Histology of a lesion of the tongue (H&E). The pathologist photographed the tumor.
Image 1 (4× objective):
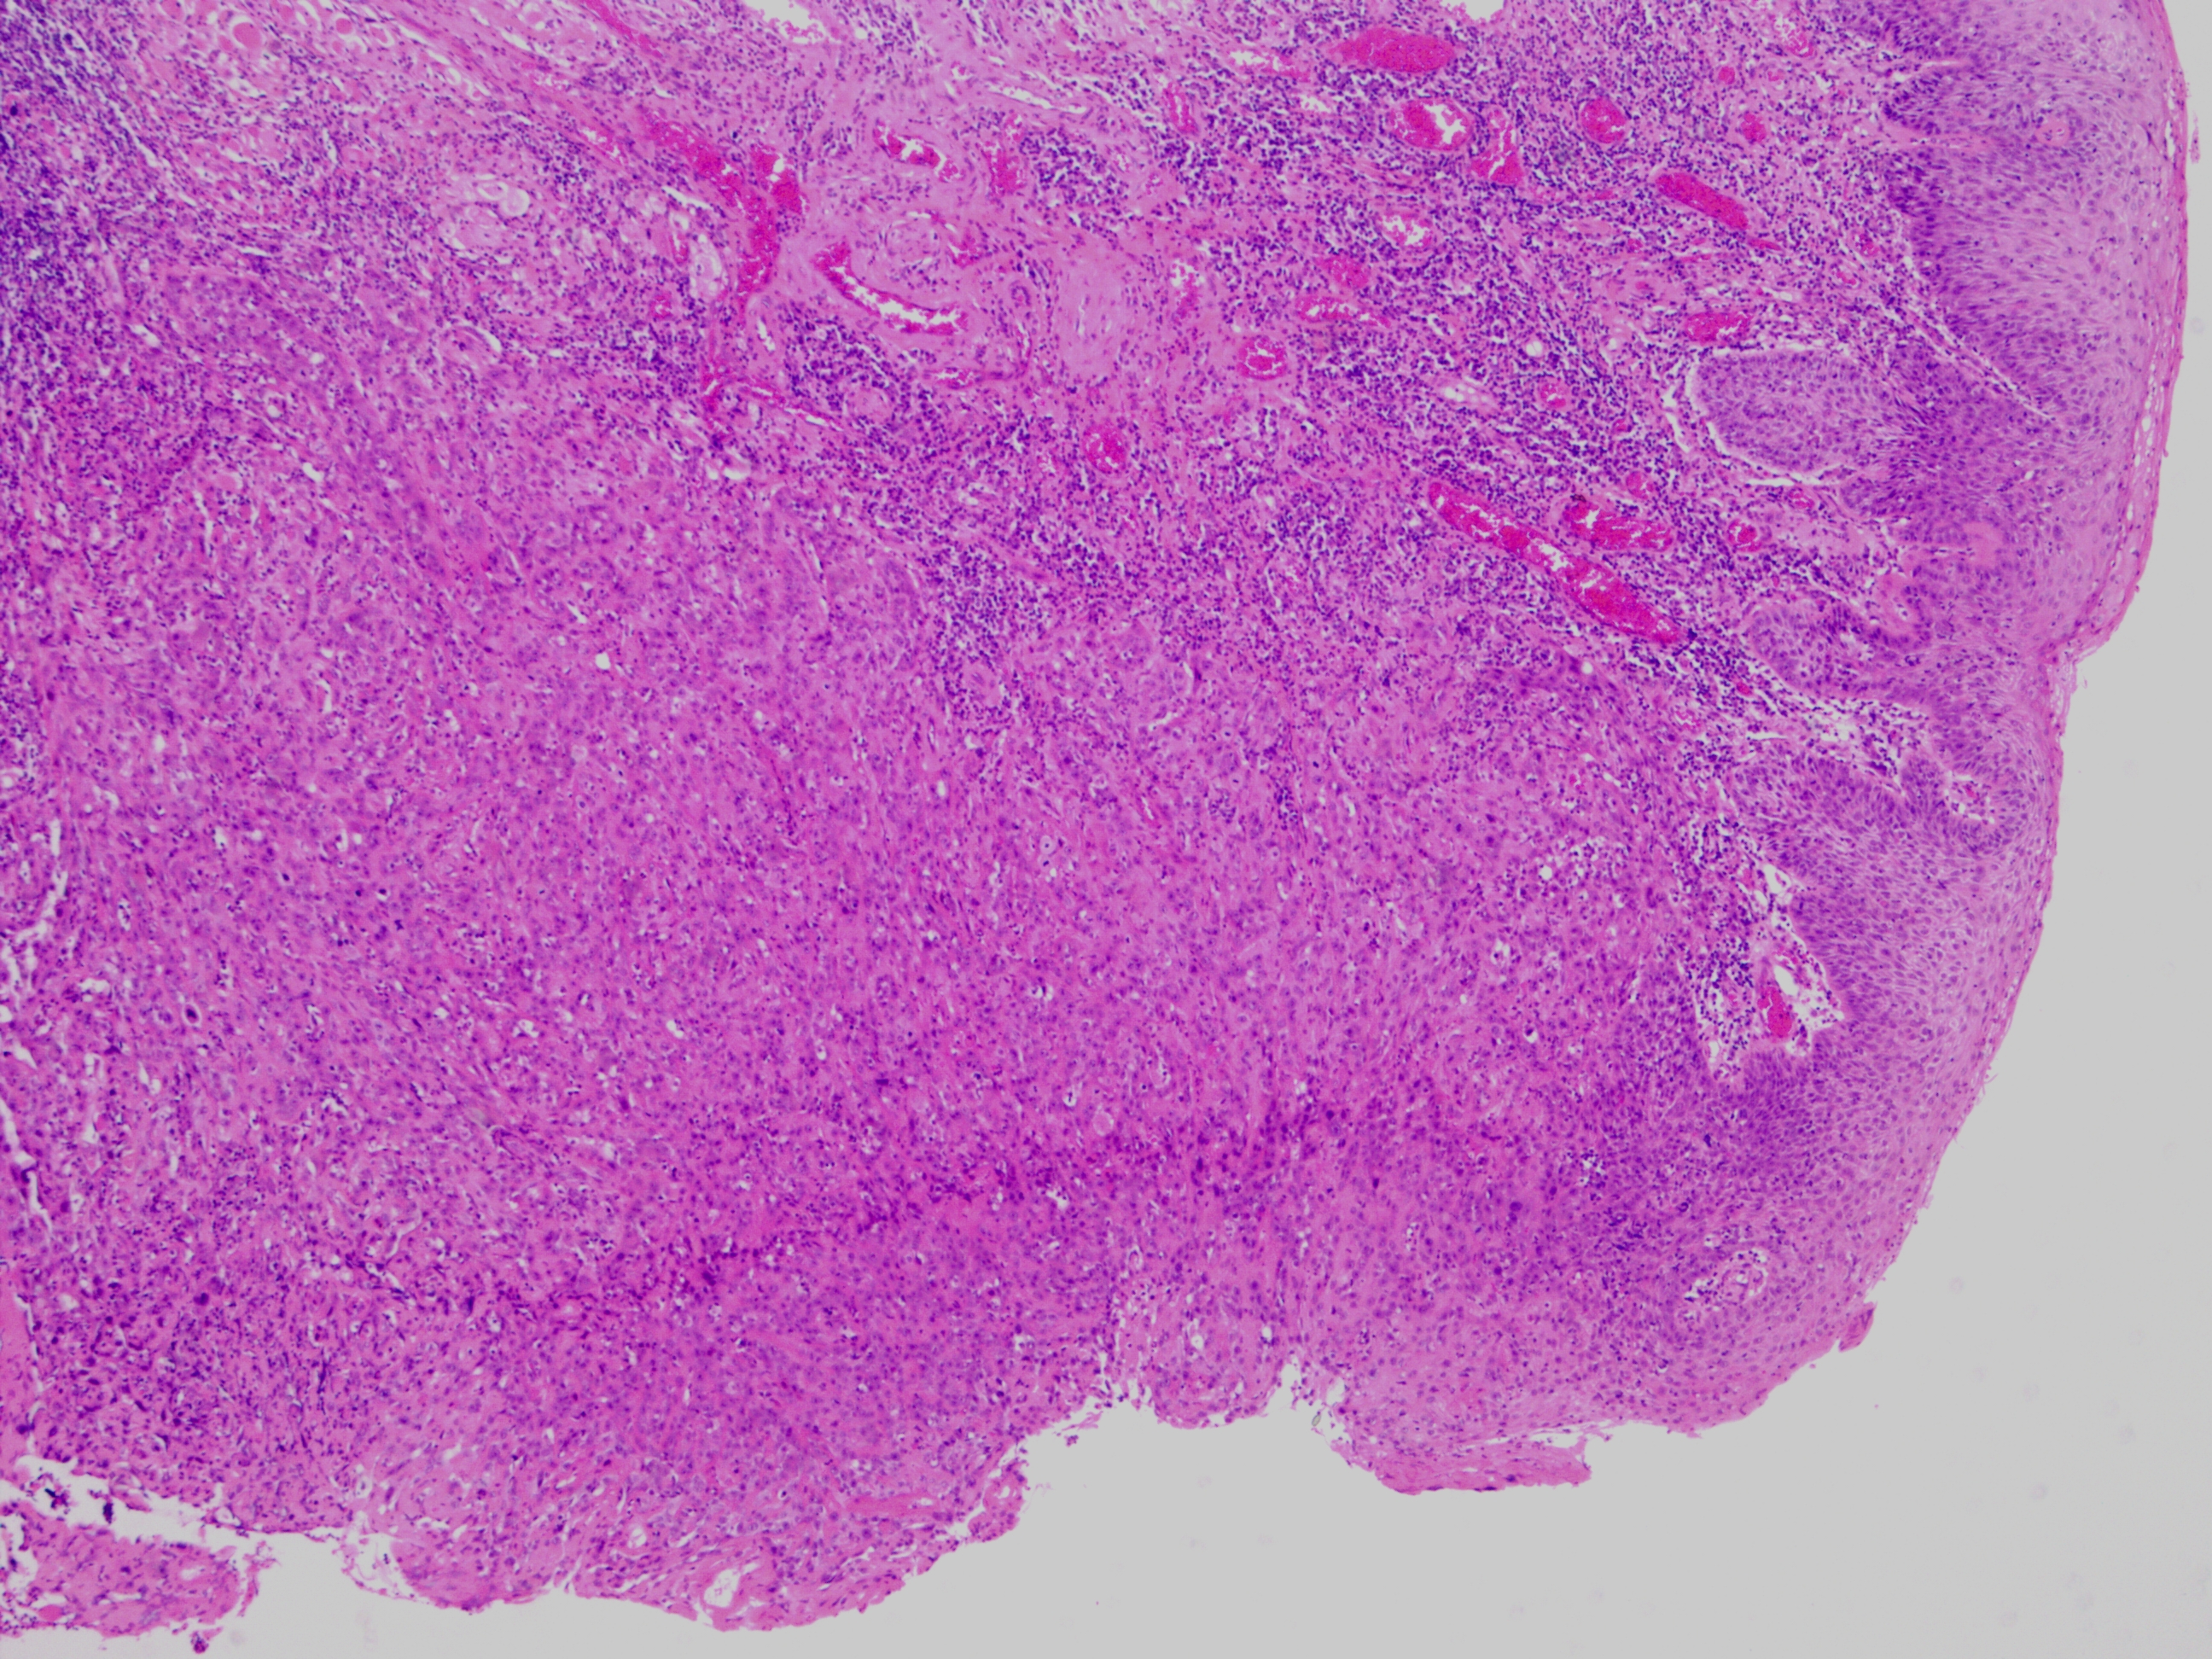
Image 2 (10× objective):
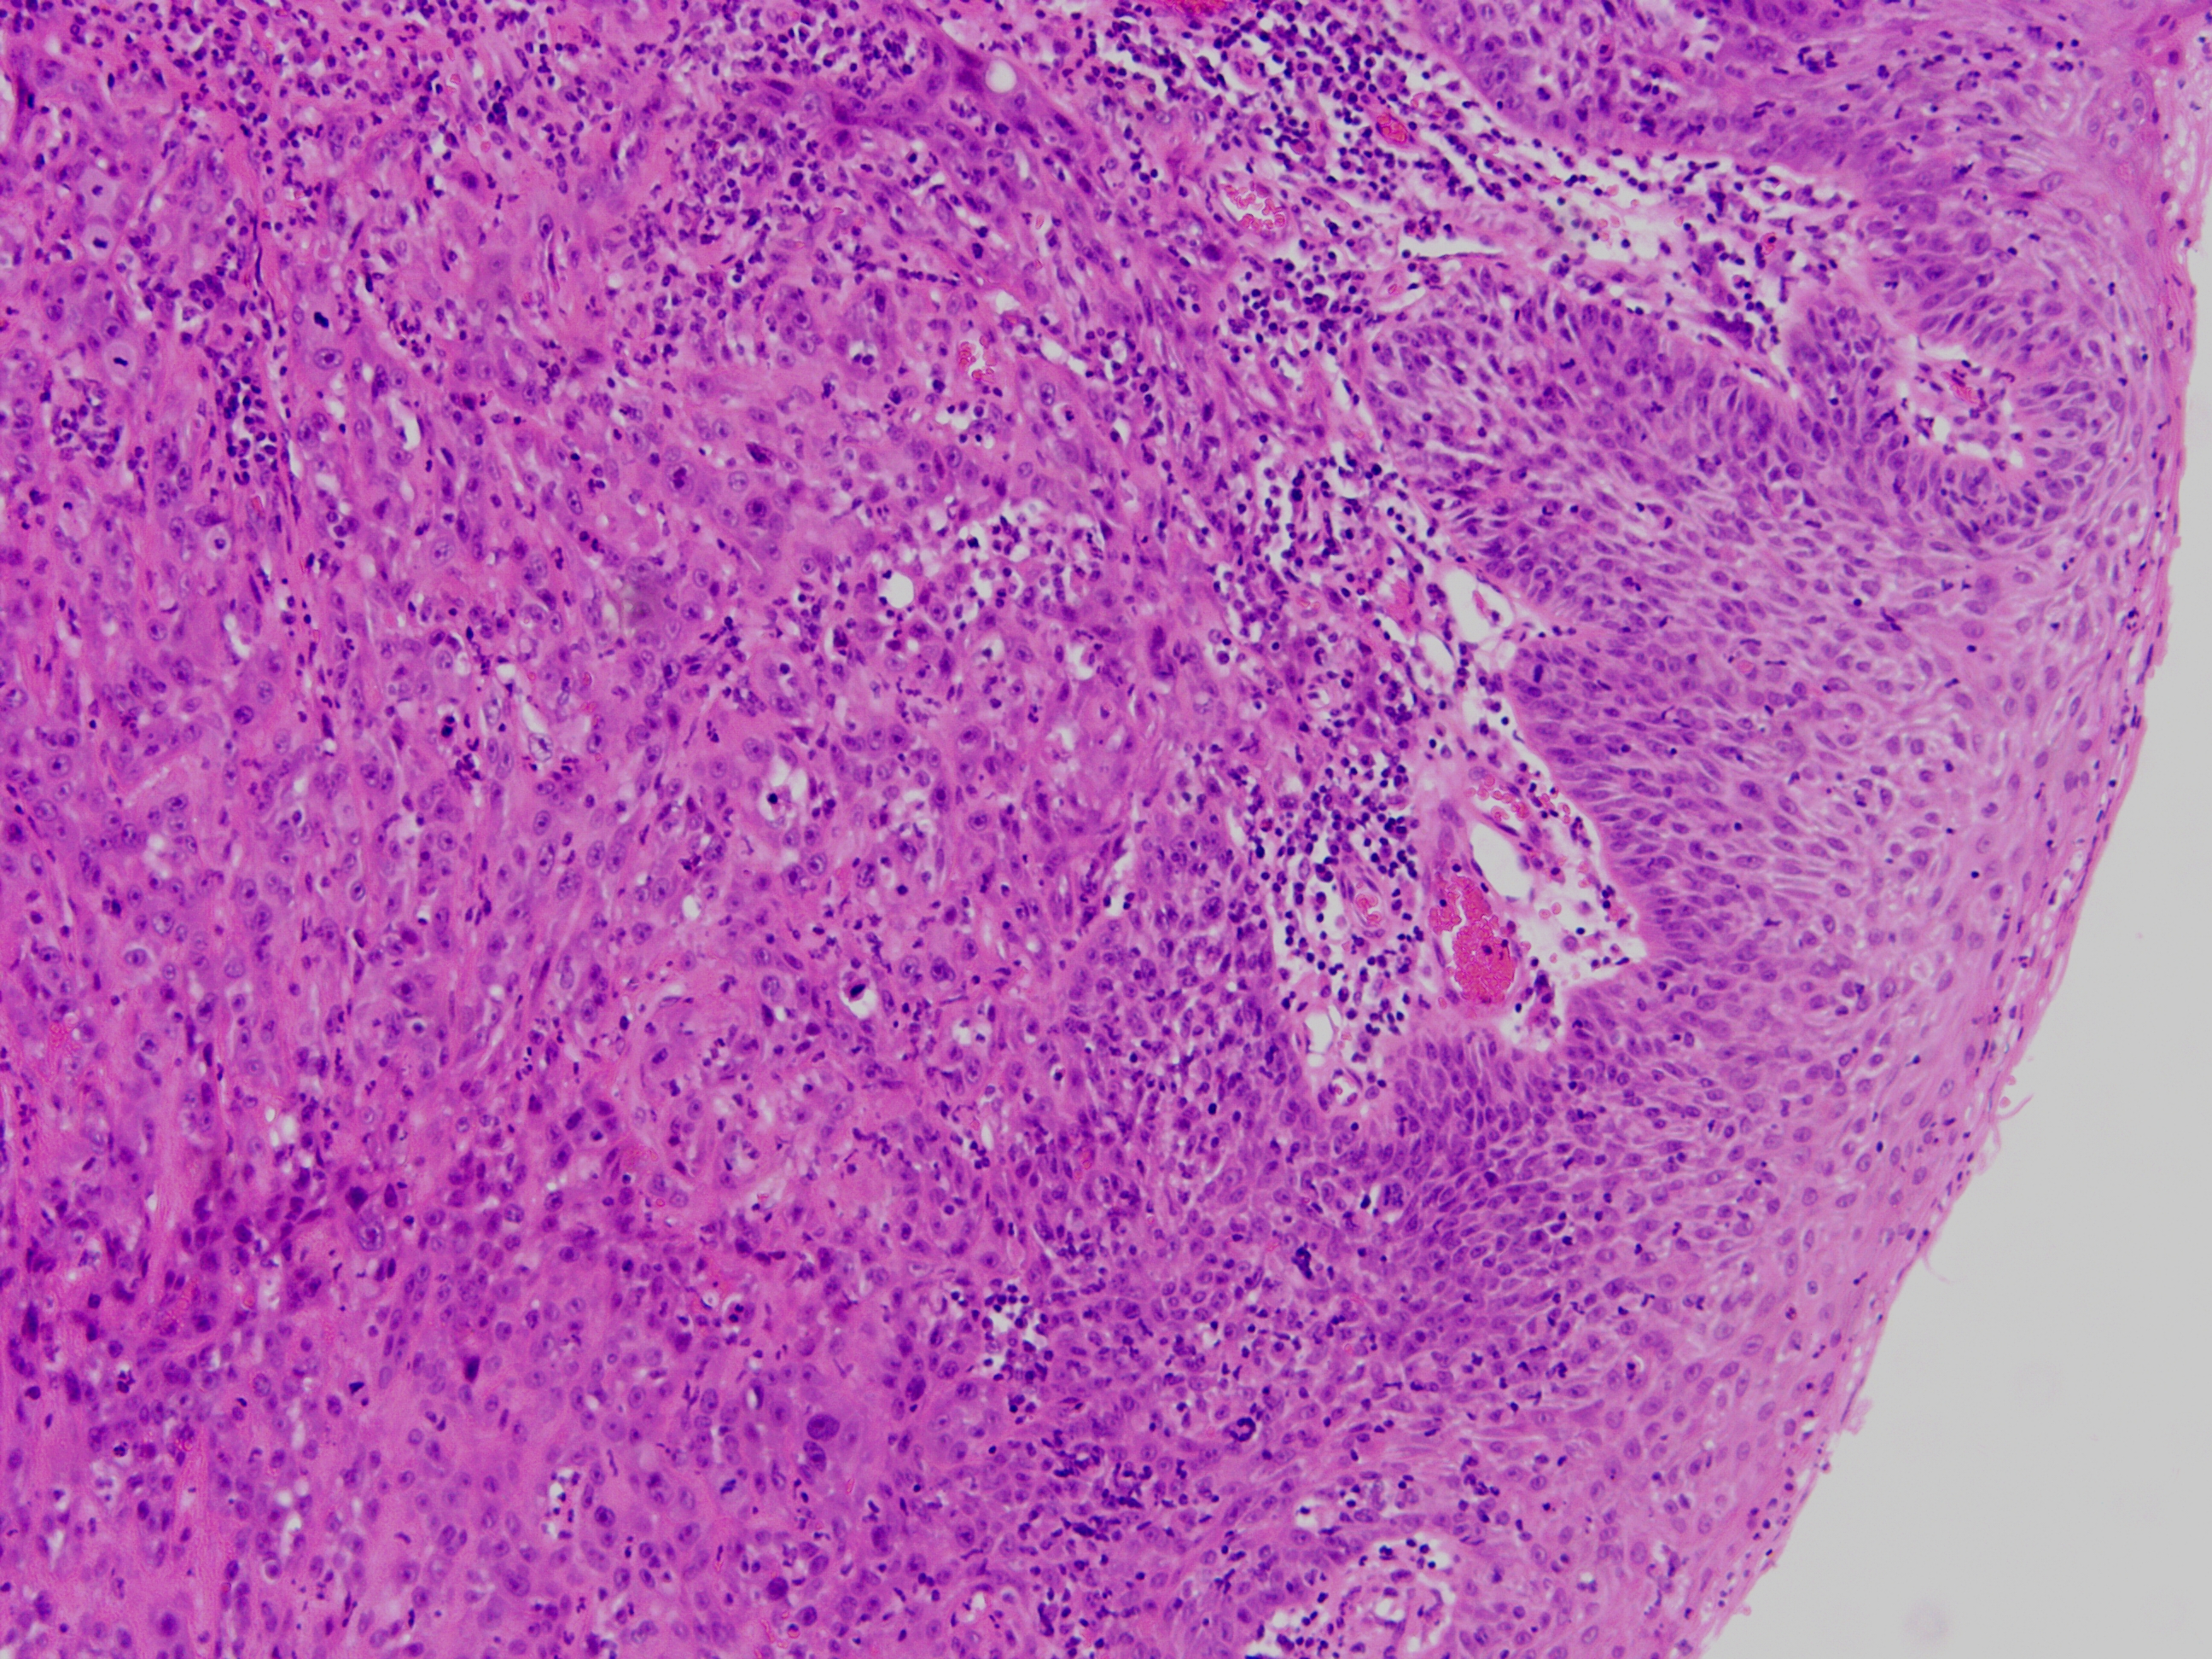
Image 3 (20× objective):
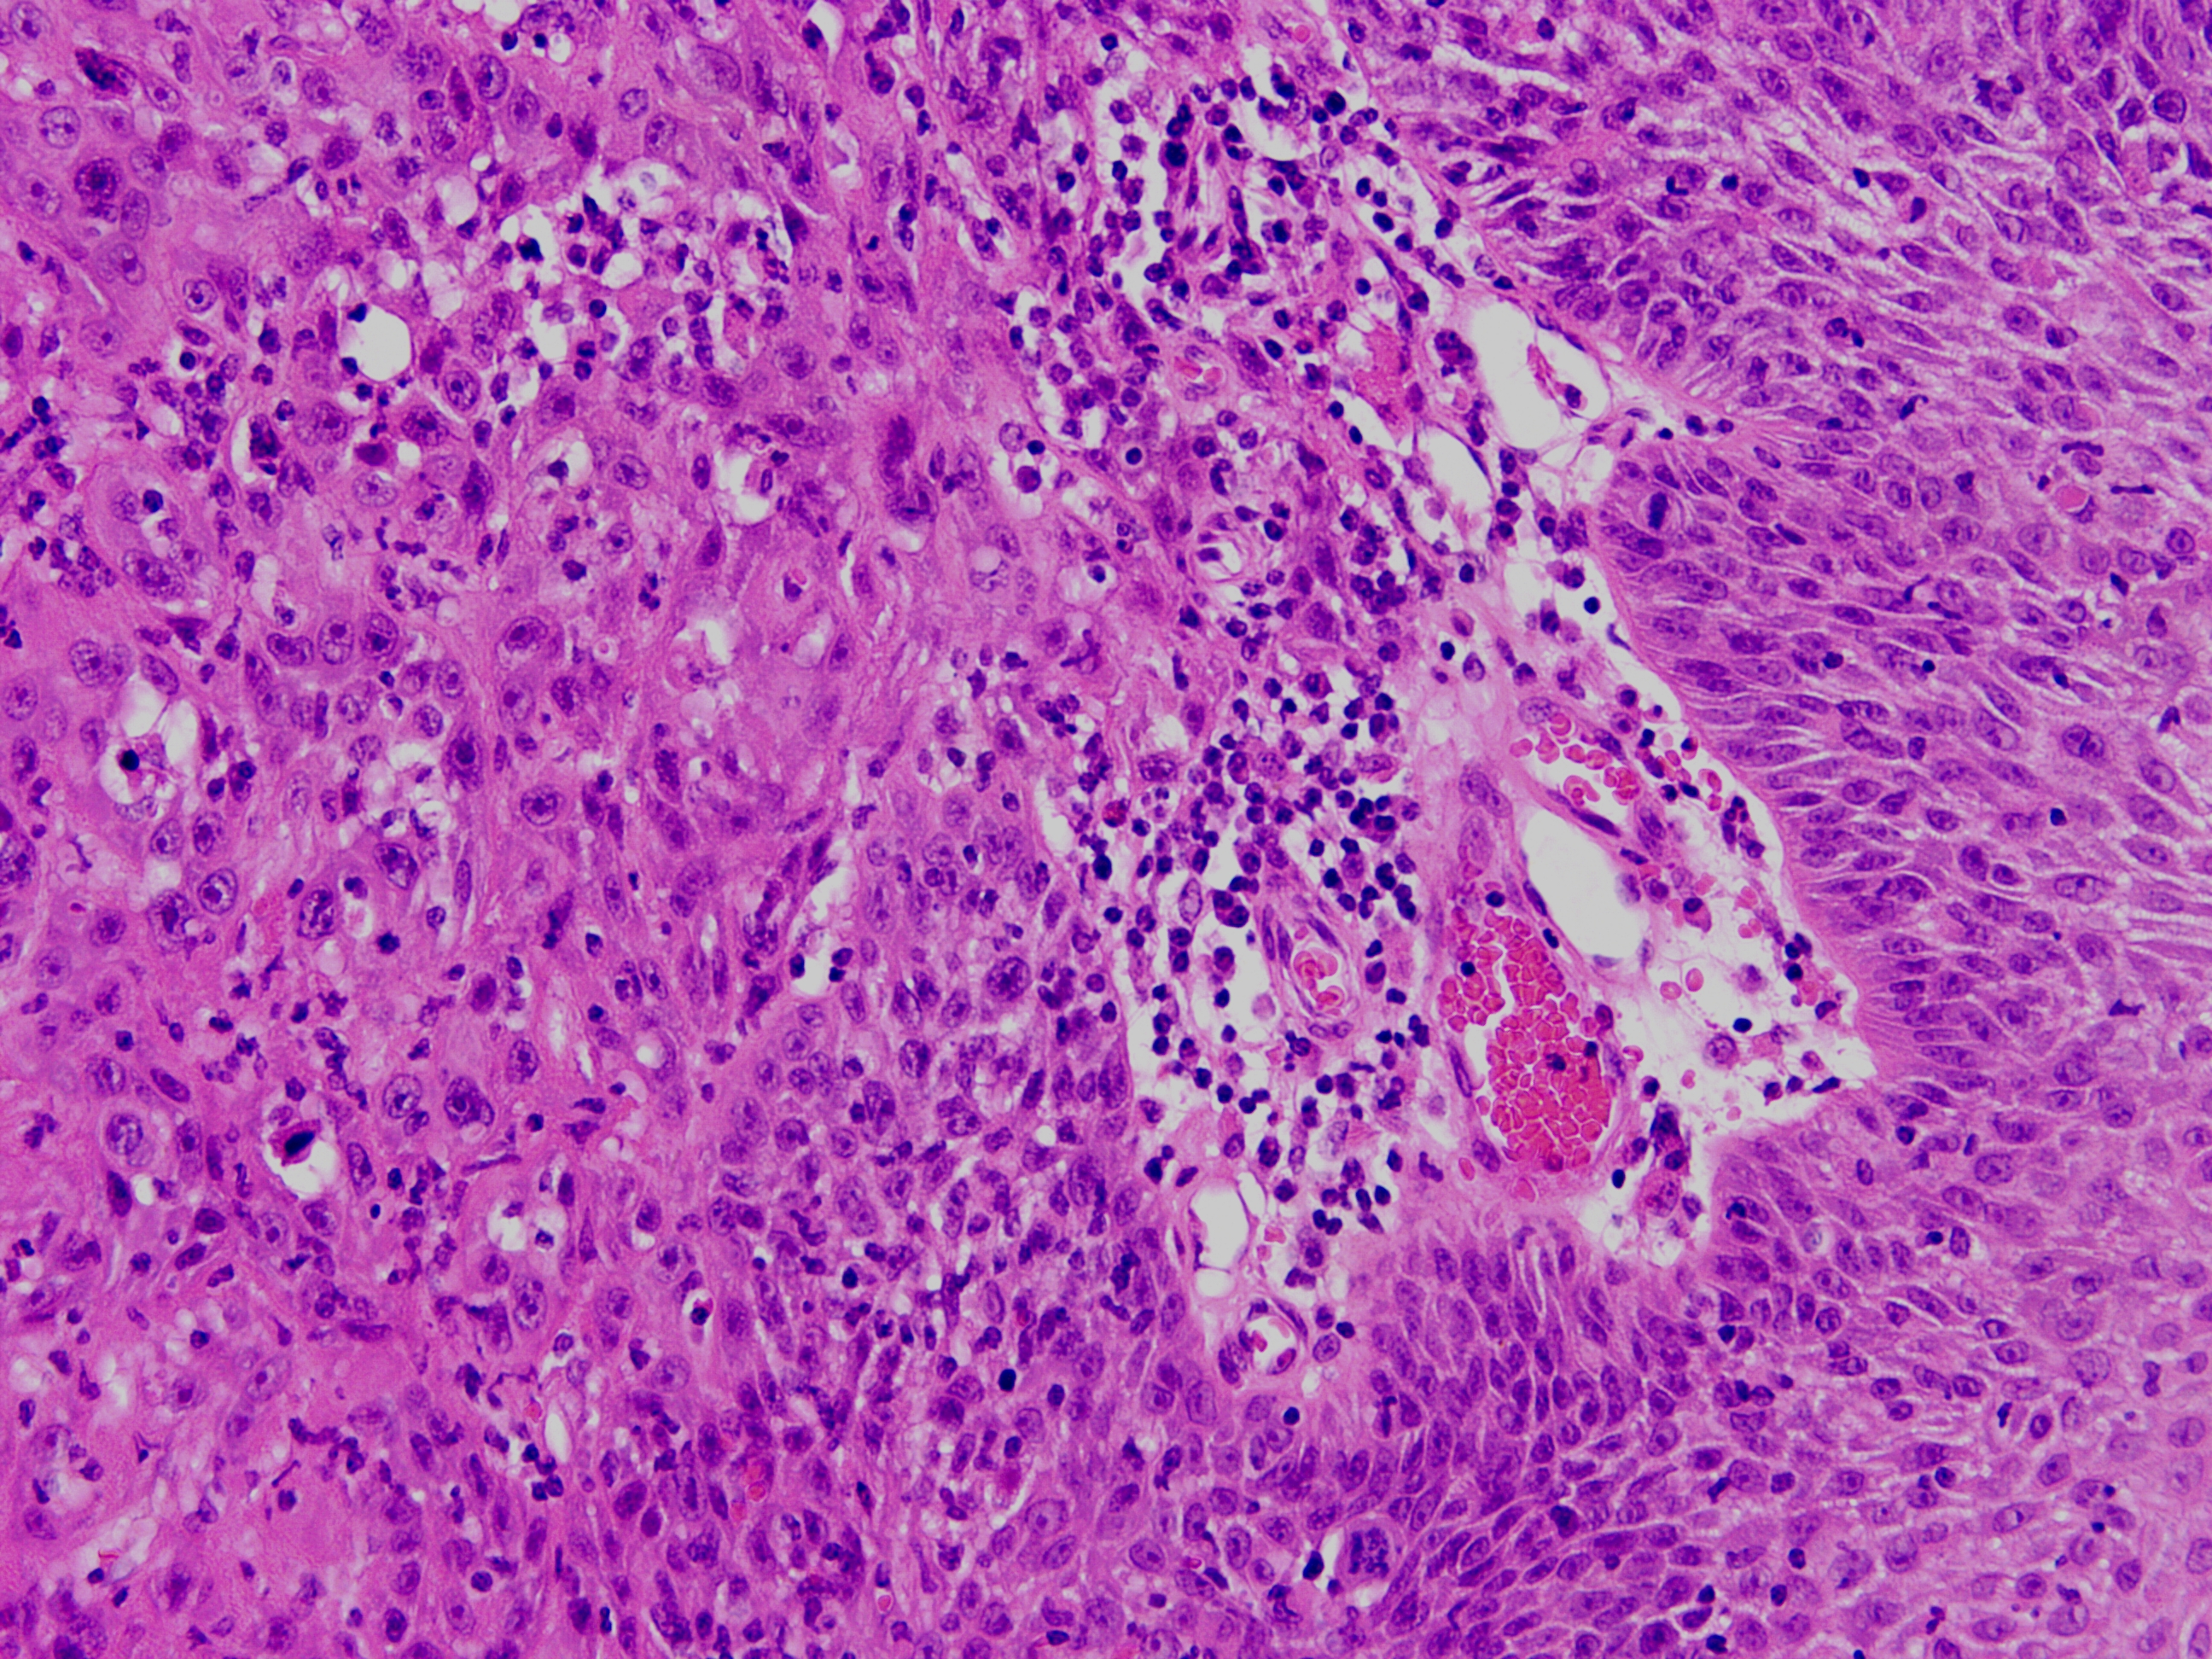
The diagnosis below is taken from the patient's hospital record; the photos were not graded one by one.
The diagnosis is poorly differentiated oral squamous cell carcinoma.